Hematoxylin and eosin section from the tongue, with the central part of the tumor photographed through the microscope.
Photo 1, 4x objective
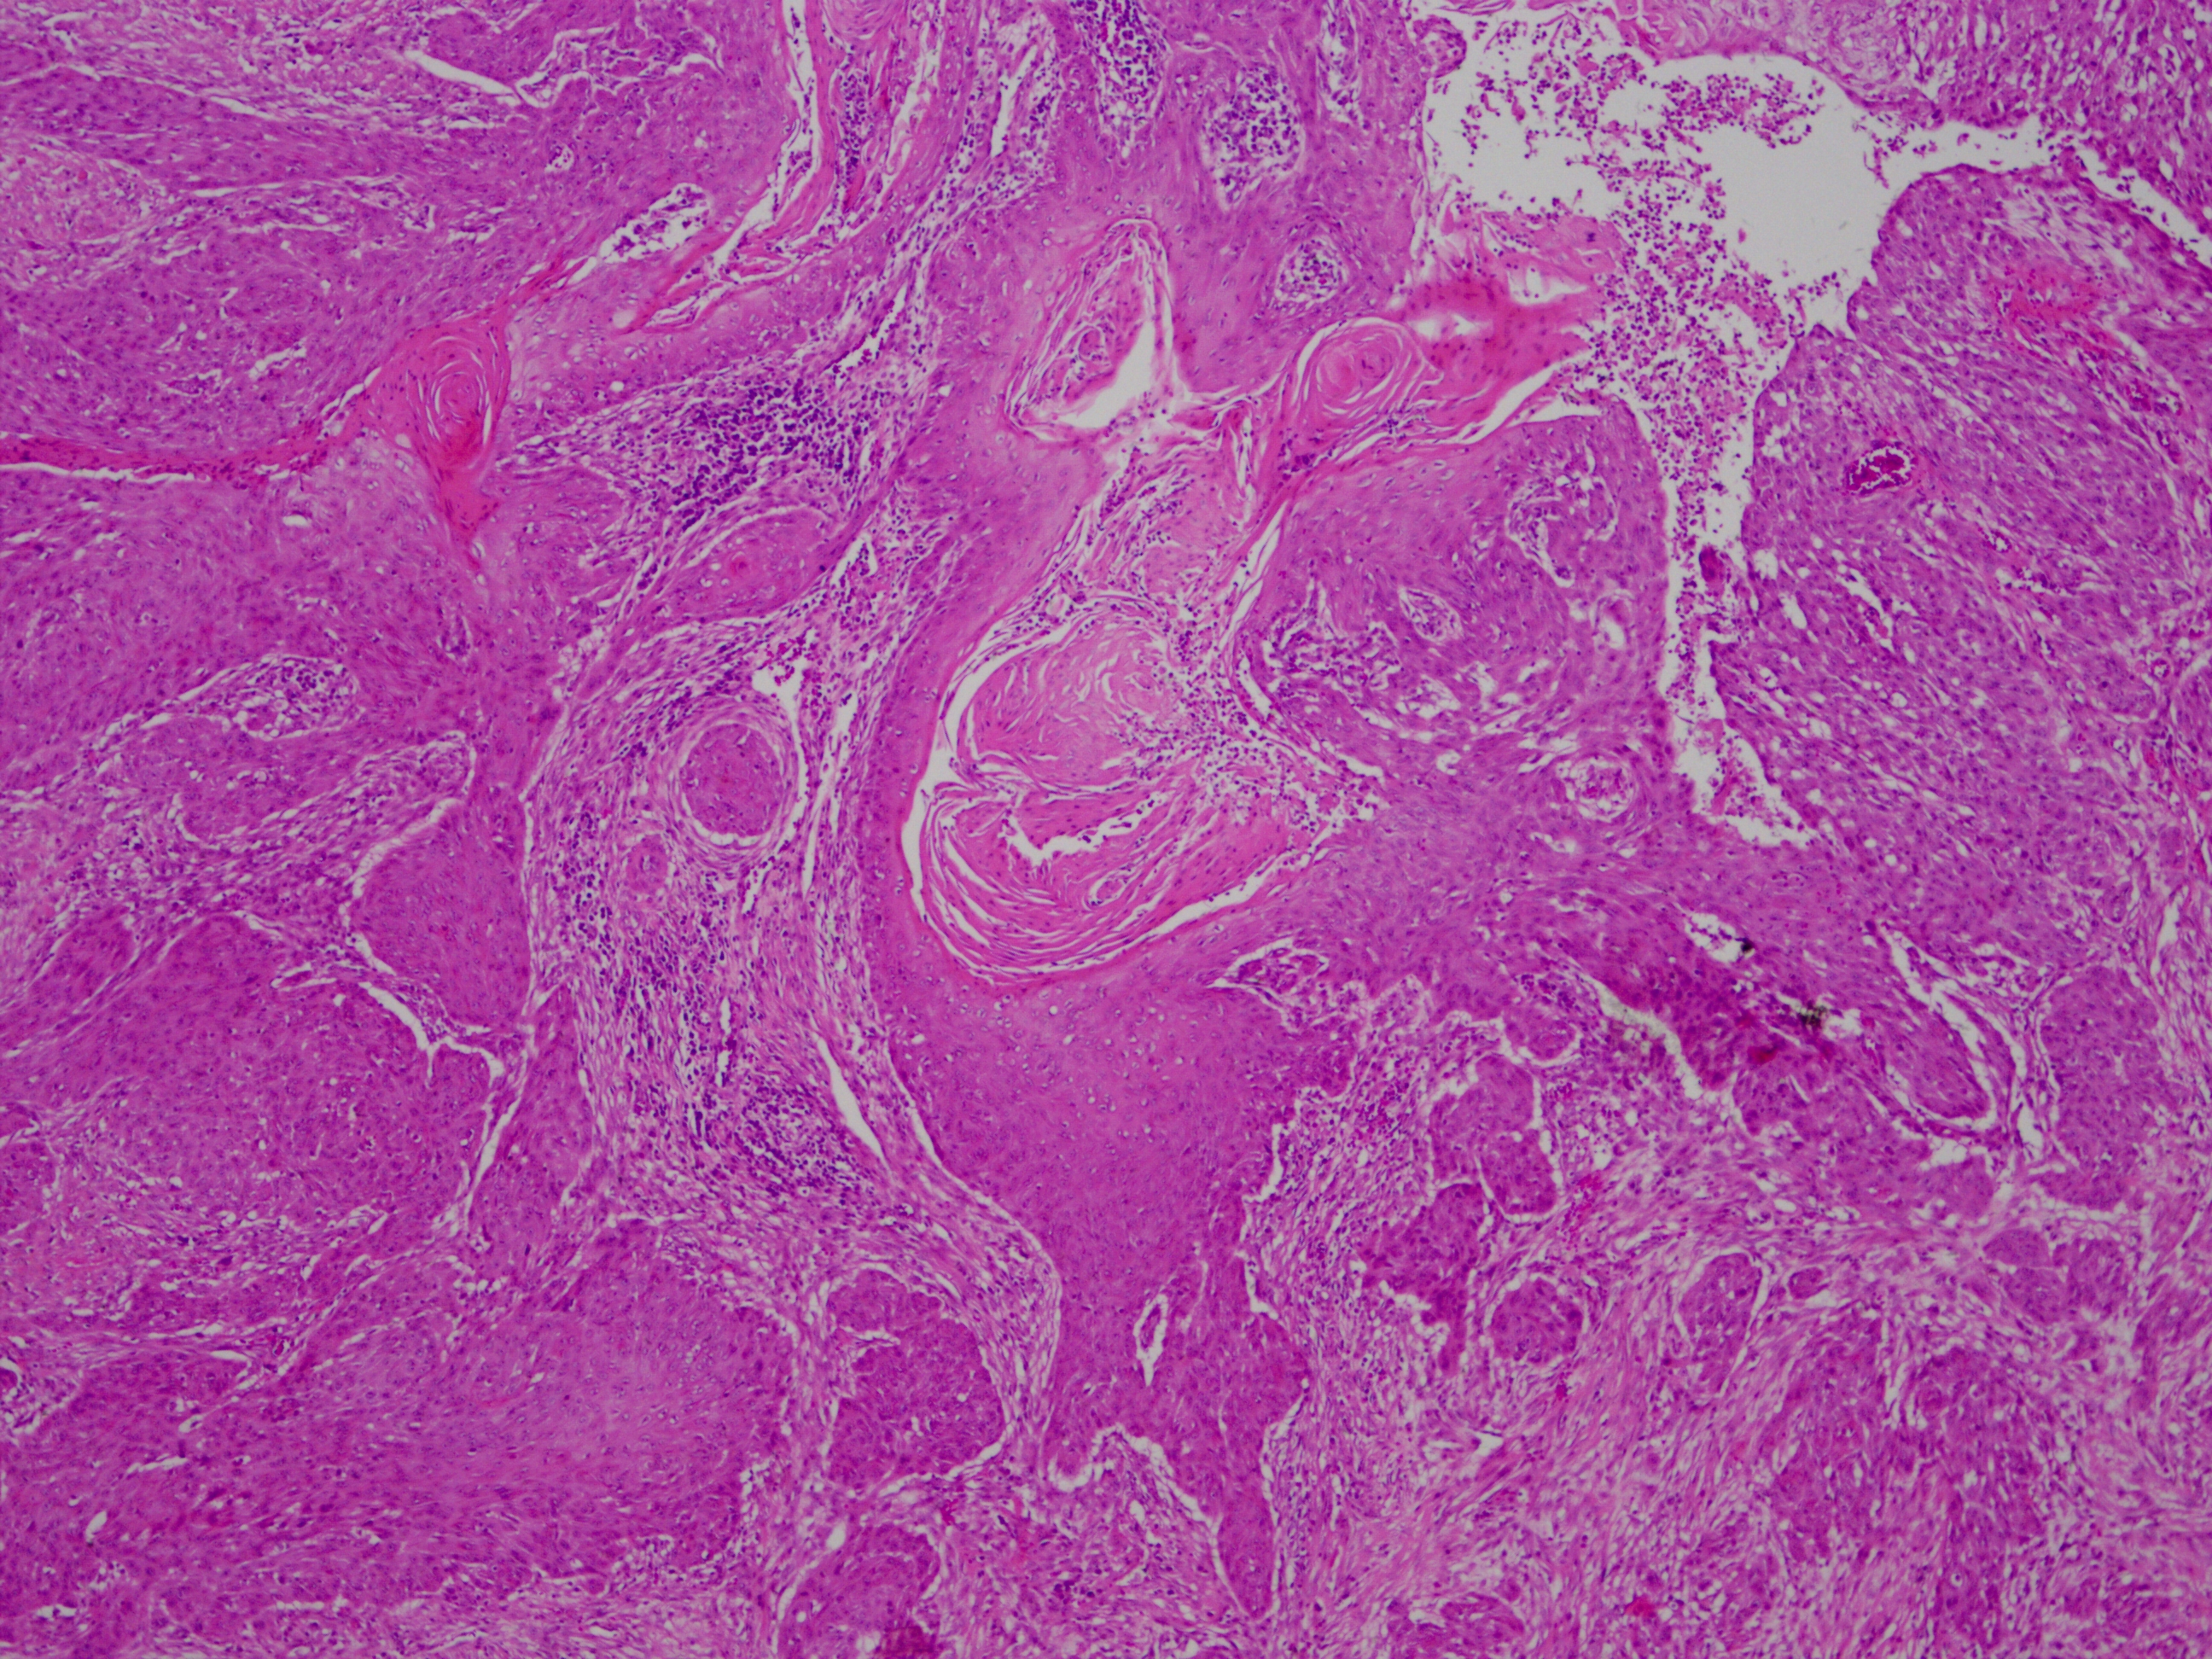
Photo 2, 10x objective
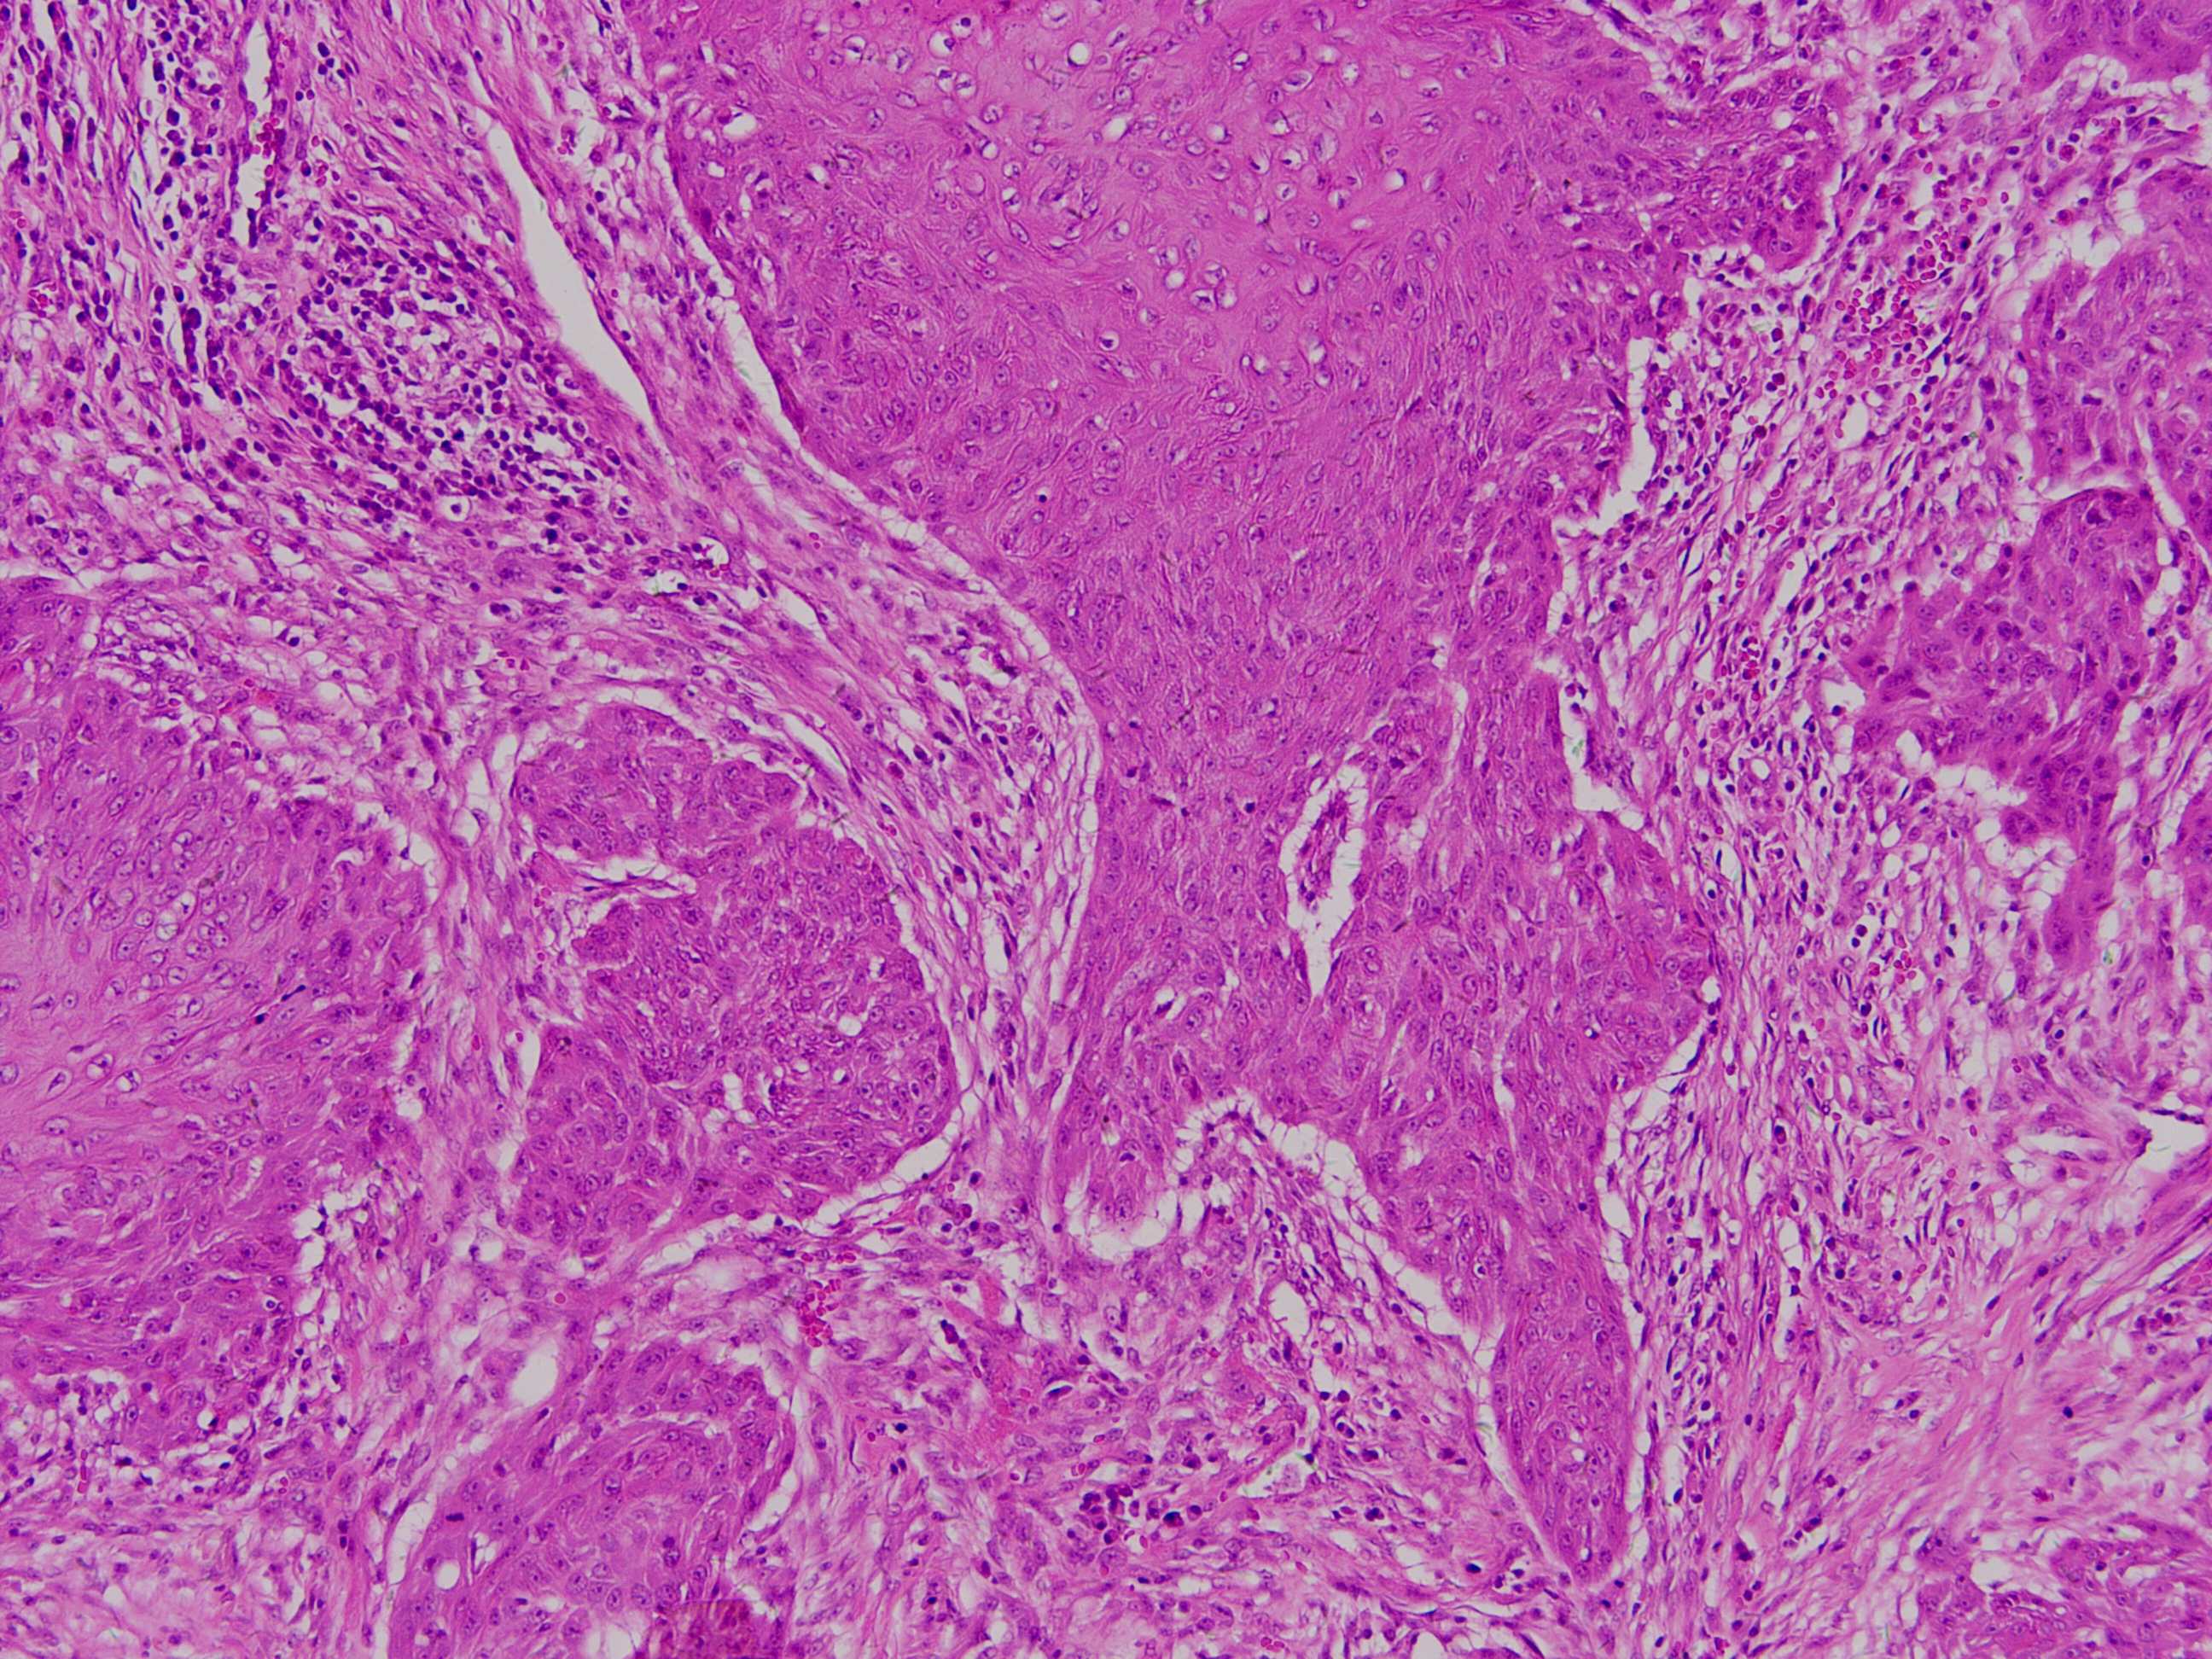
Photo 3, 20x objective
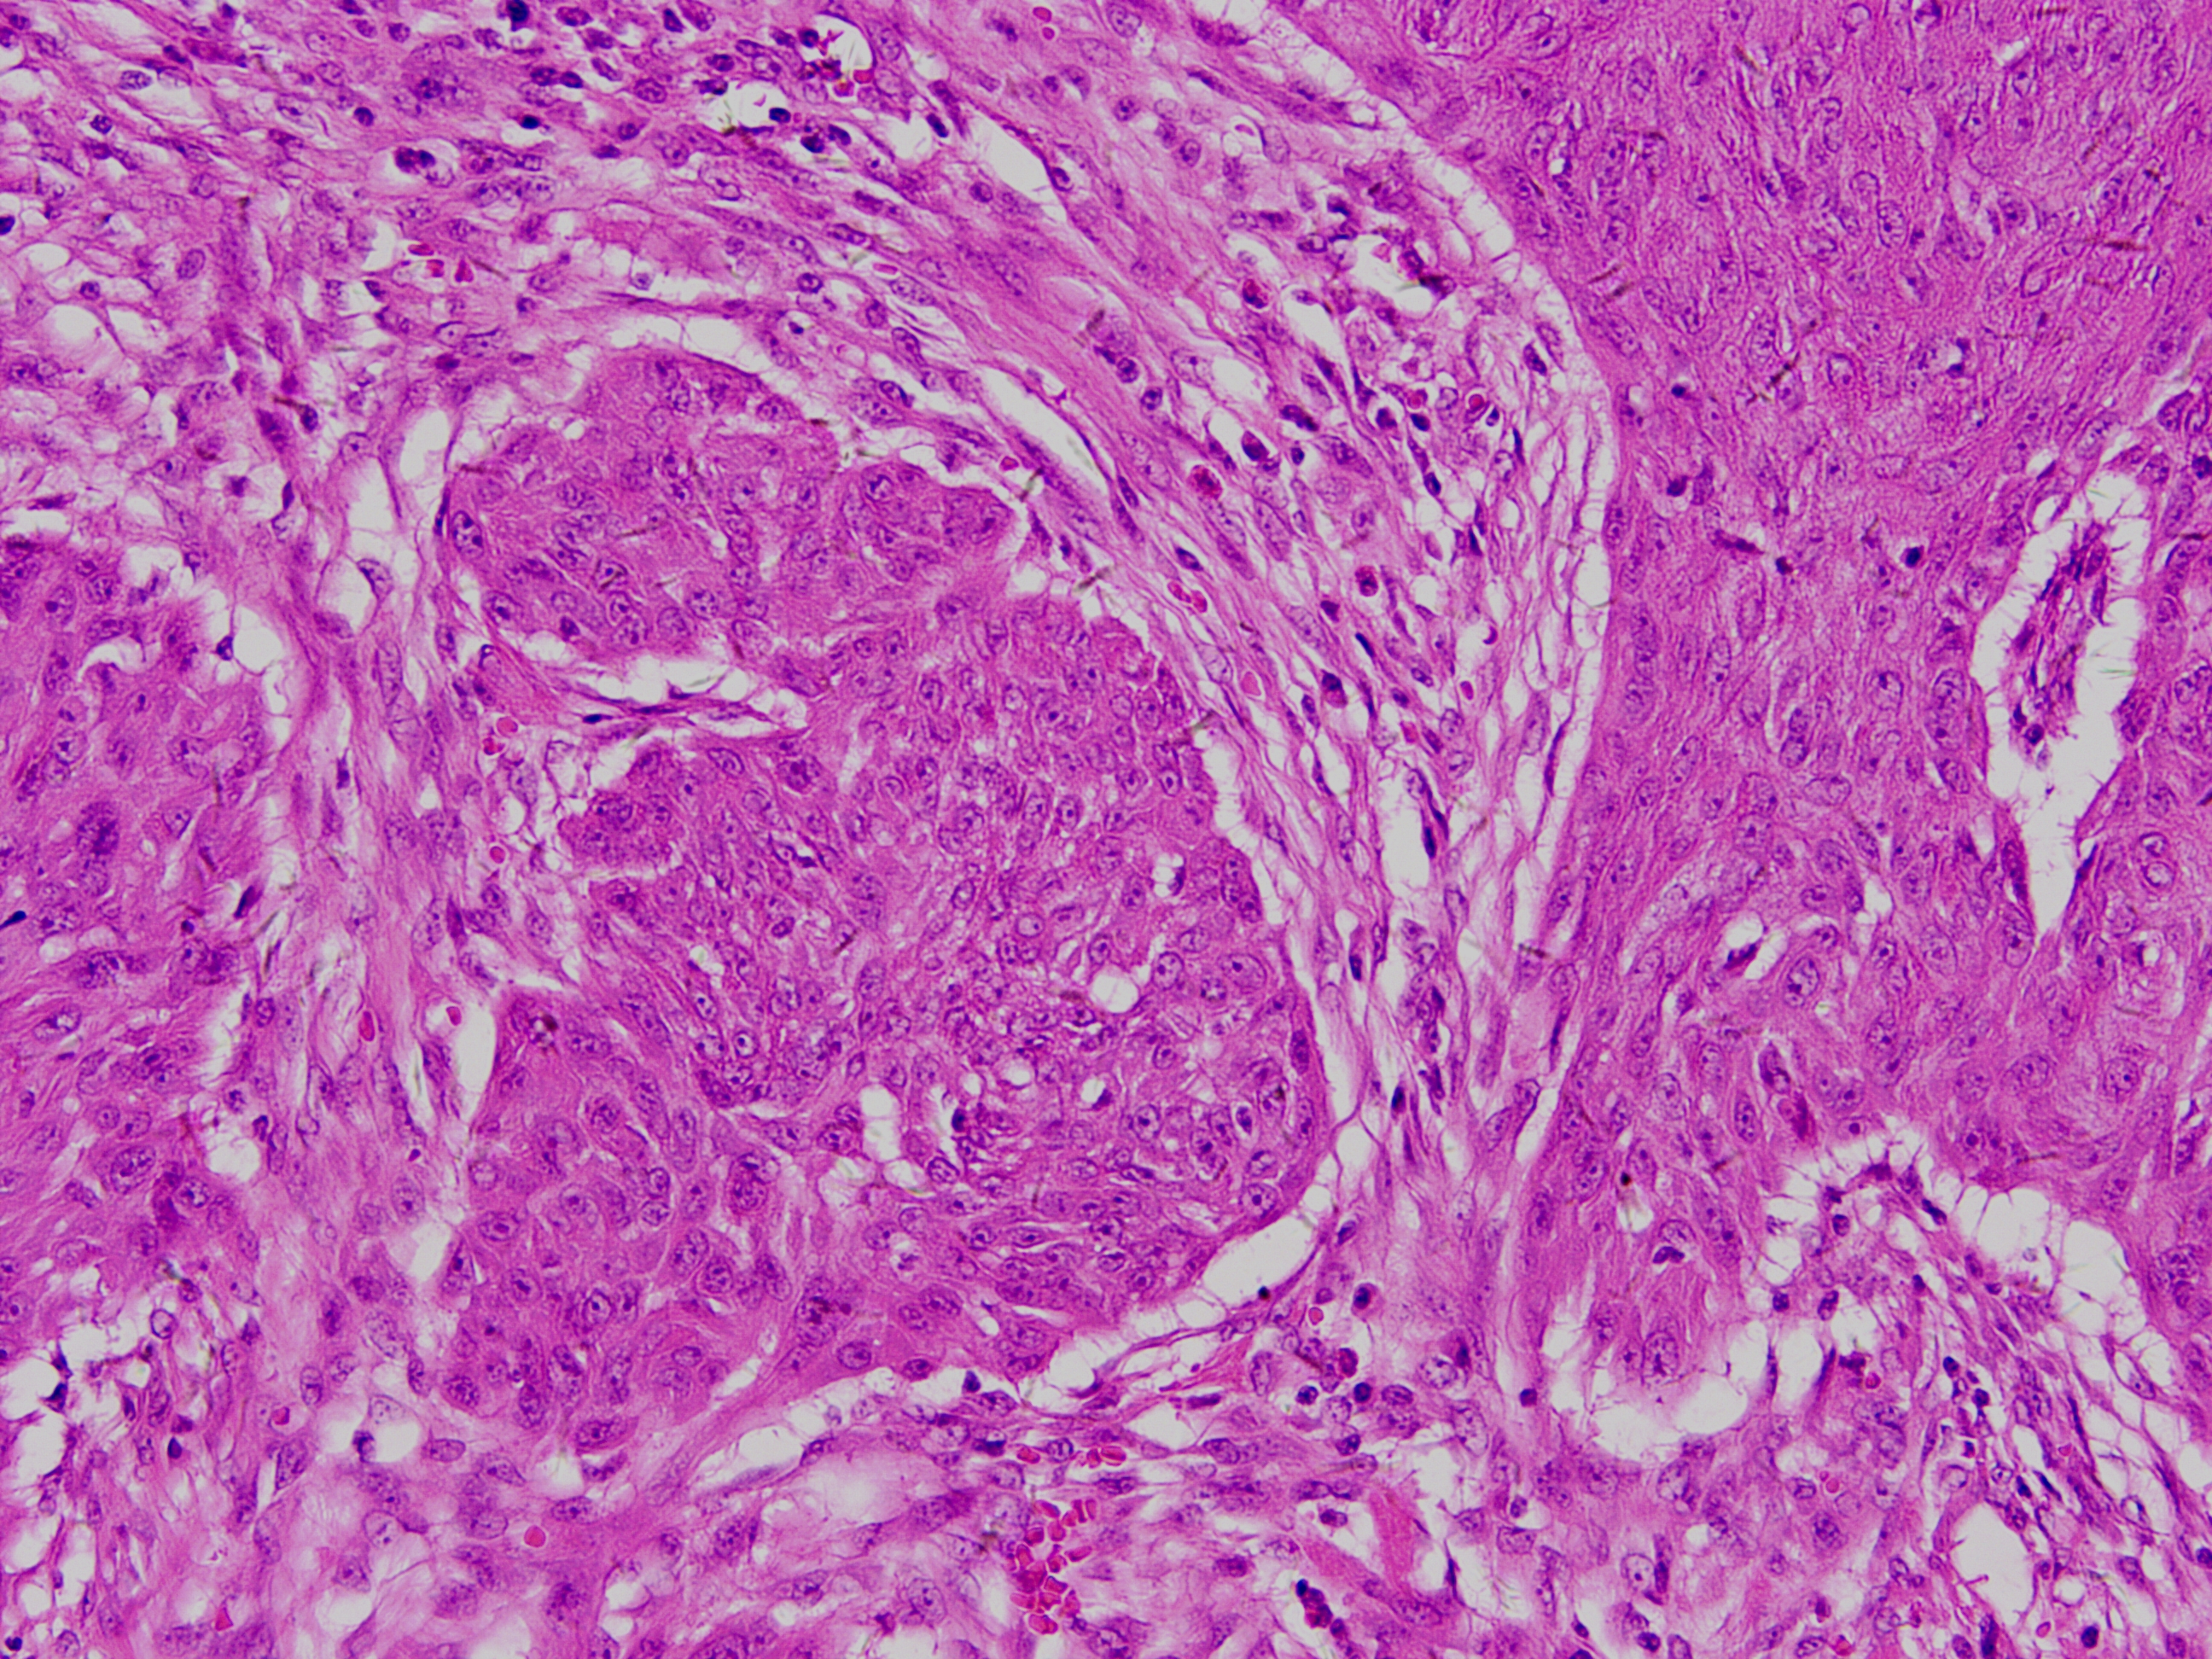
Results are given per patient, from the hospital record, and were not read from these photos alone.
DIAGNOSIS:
Squamous cell carcinoma, moderately differentiated.
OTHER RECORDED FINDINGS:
The record notes perineural invasion (PNI) and metastasis to head and neck lymph nodes. The record does not list intravascular tumor emboli. The resection margin was negative.